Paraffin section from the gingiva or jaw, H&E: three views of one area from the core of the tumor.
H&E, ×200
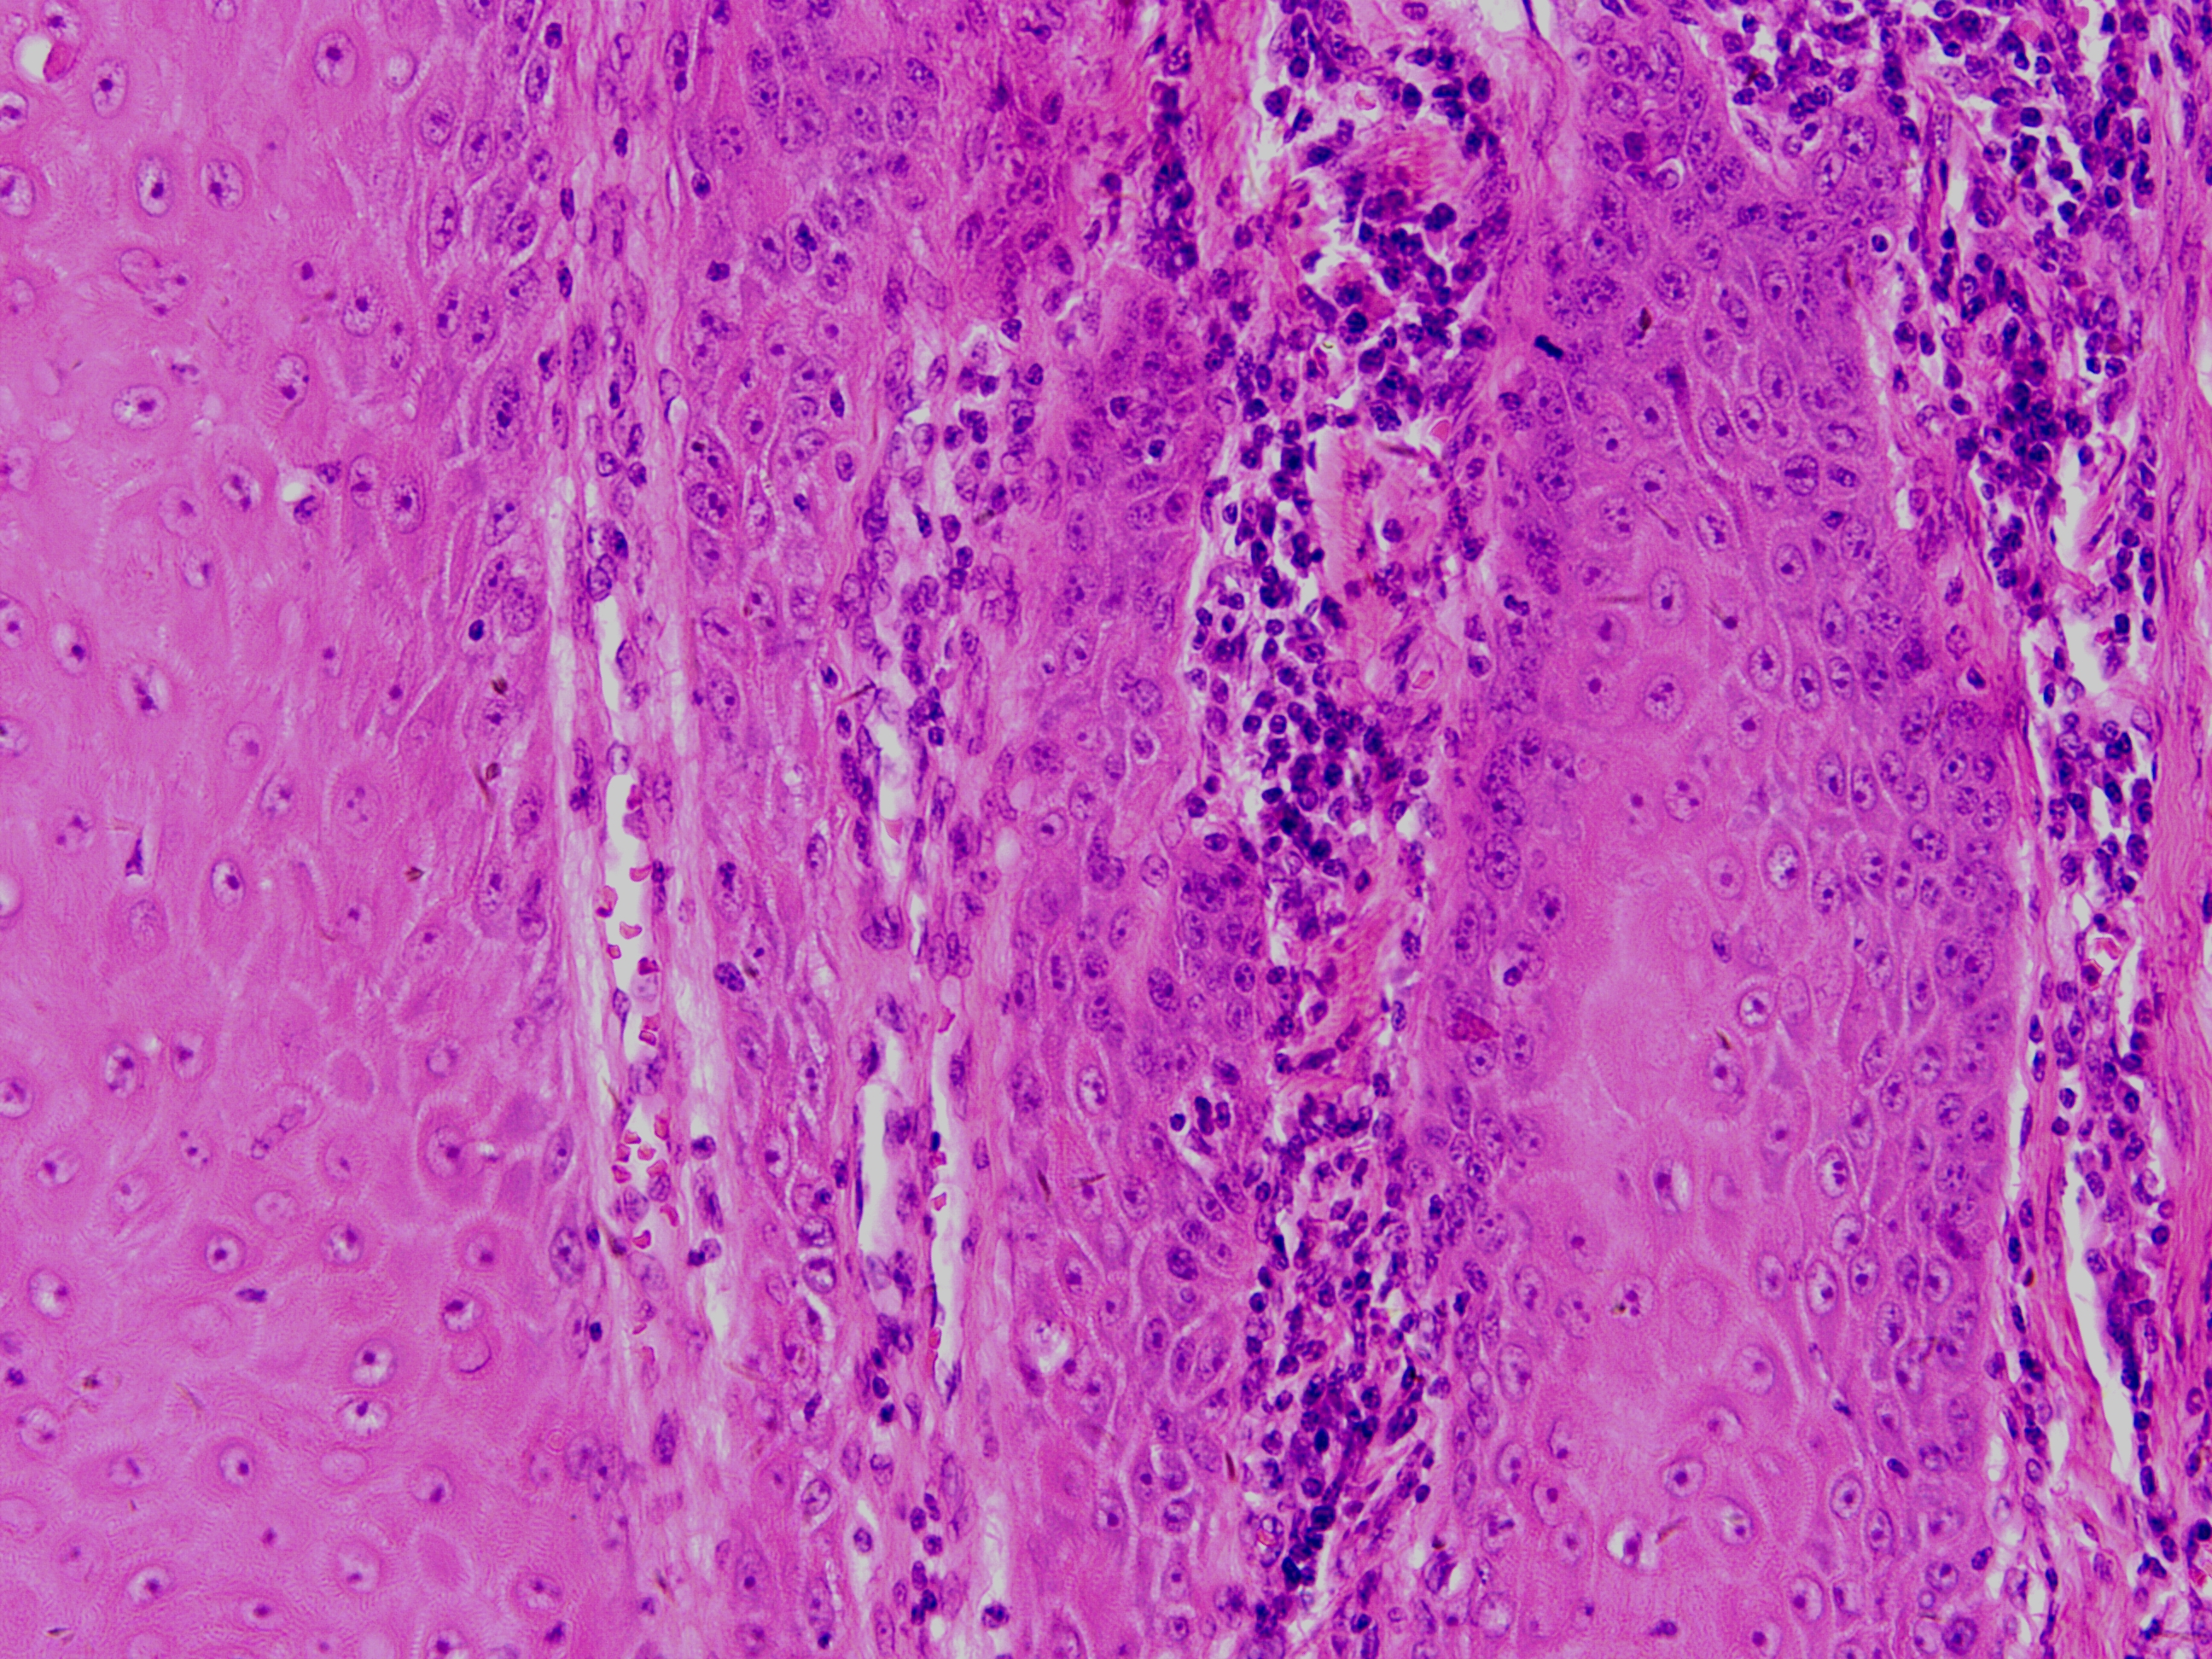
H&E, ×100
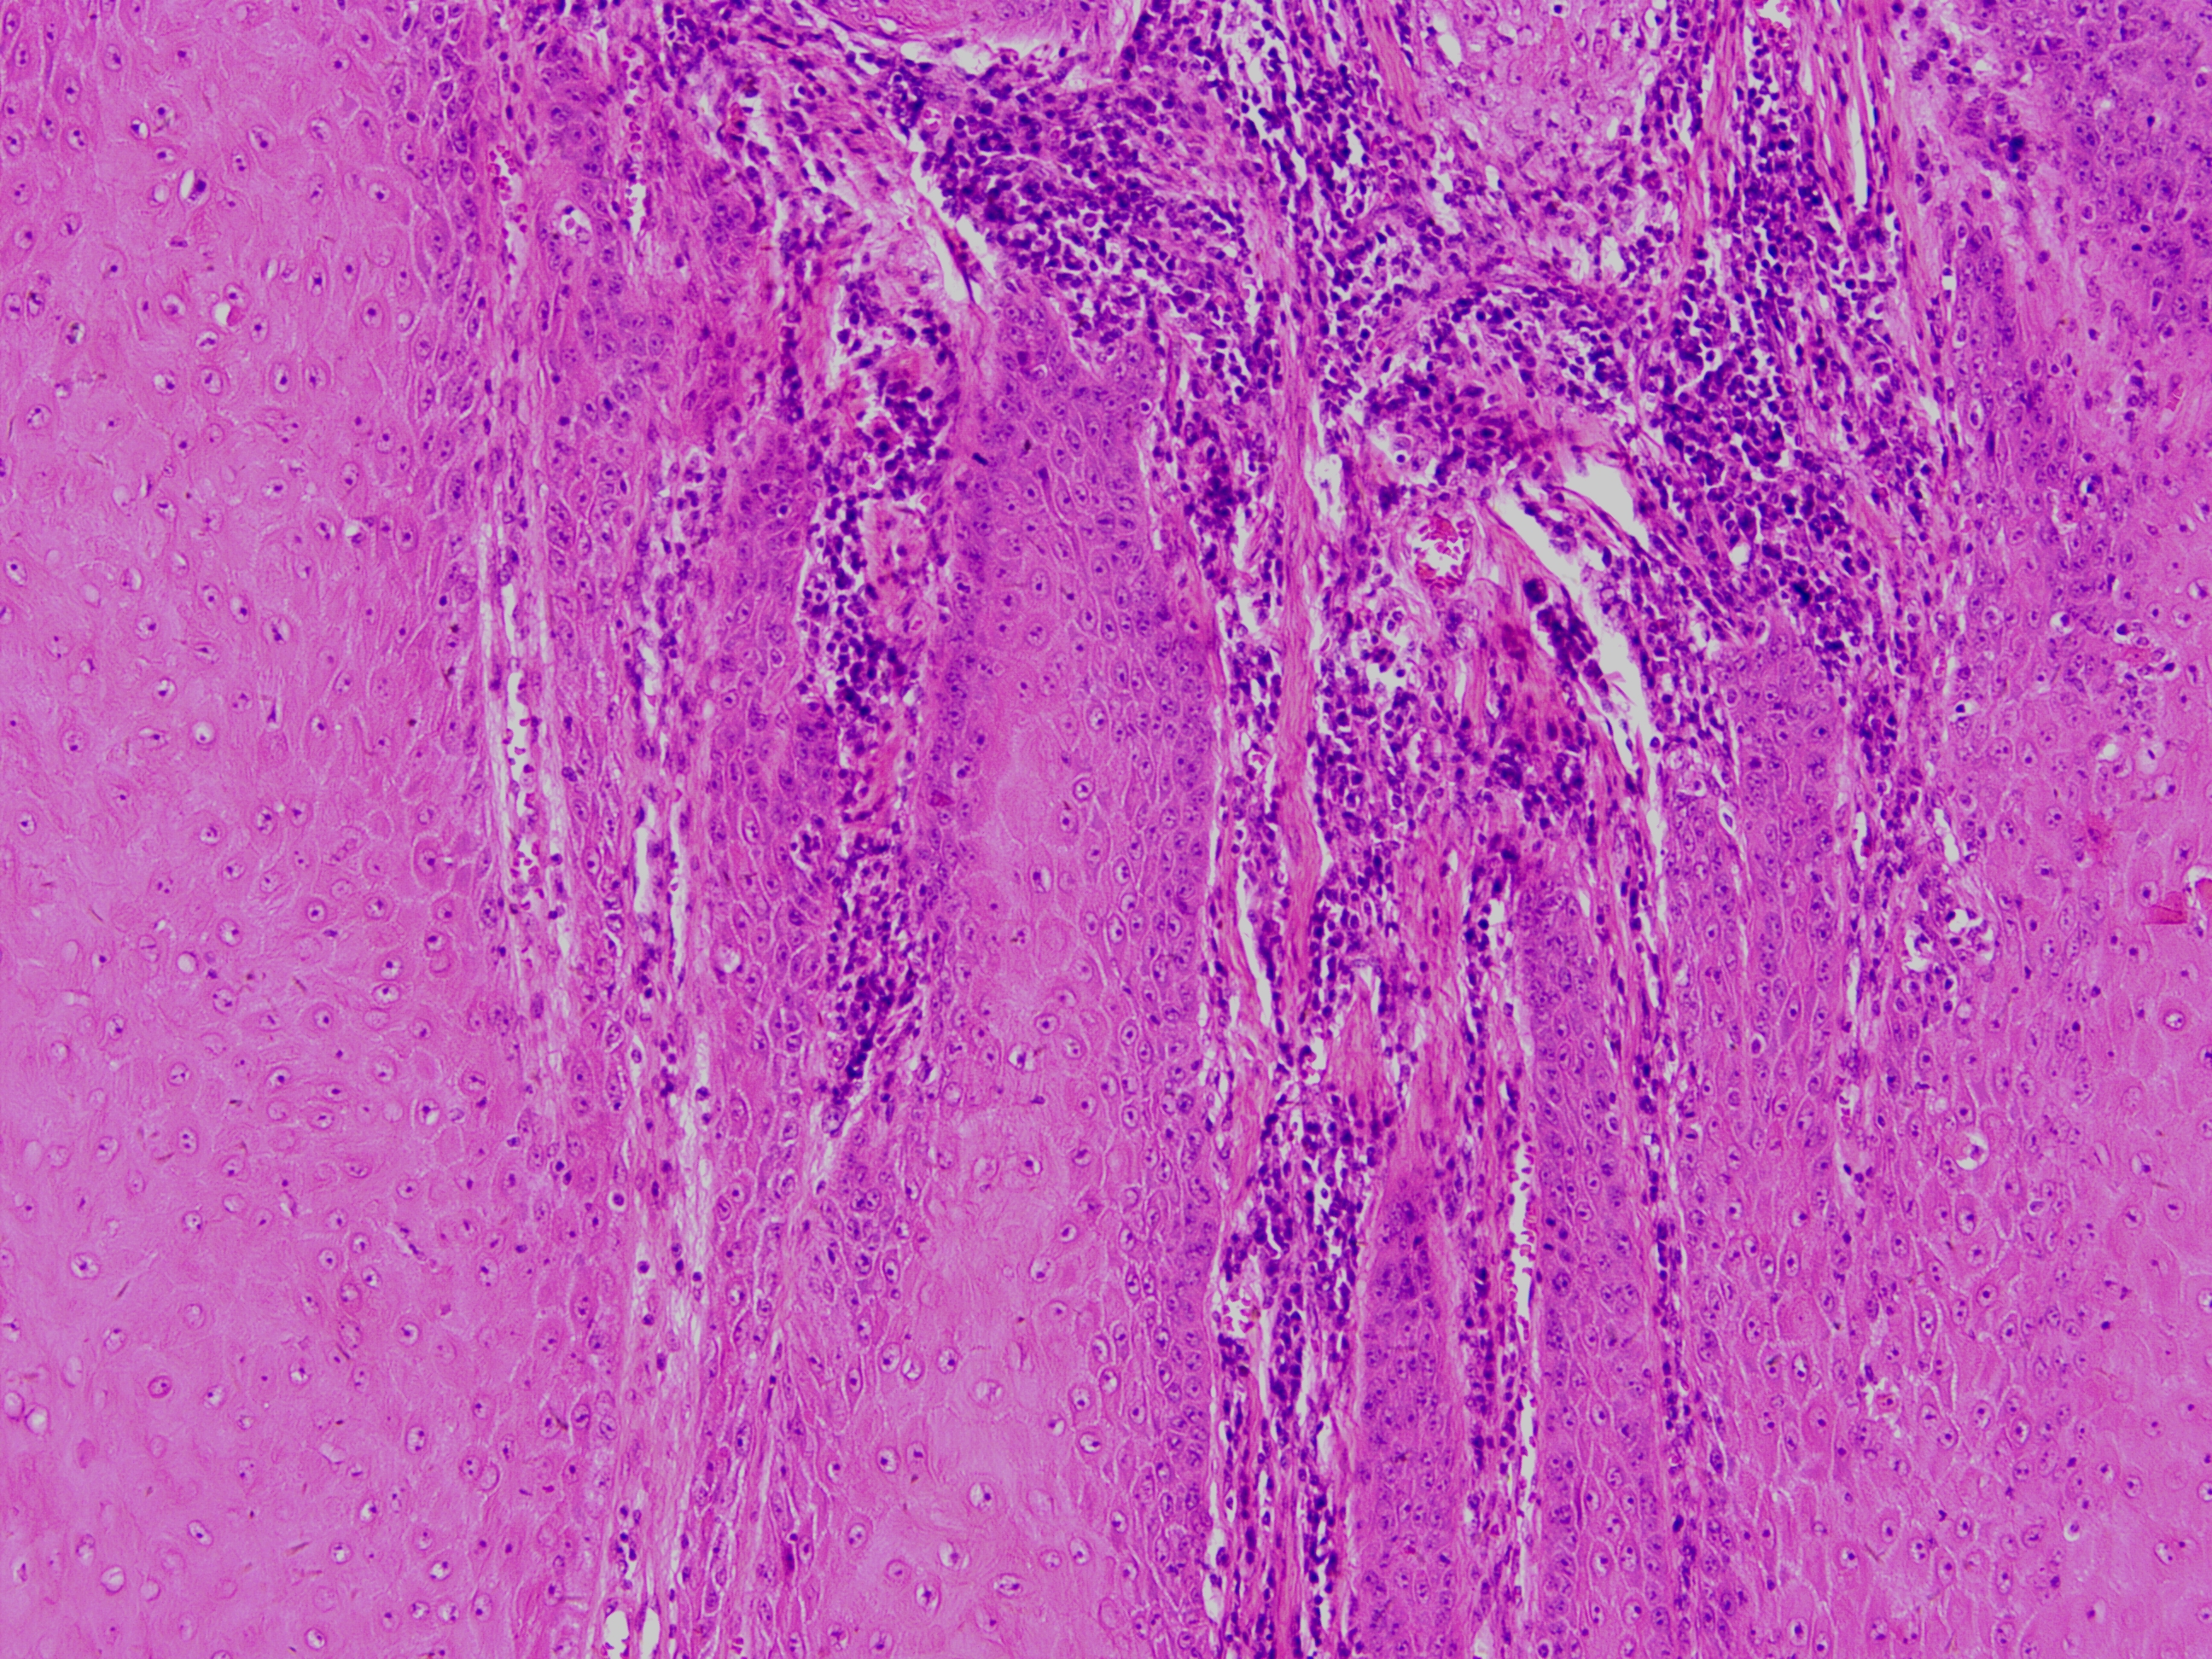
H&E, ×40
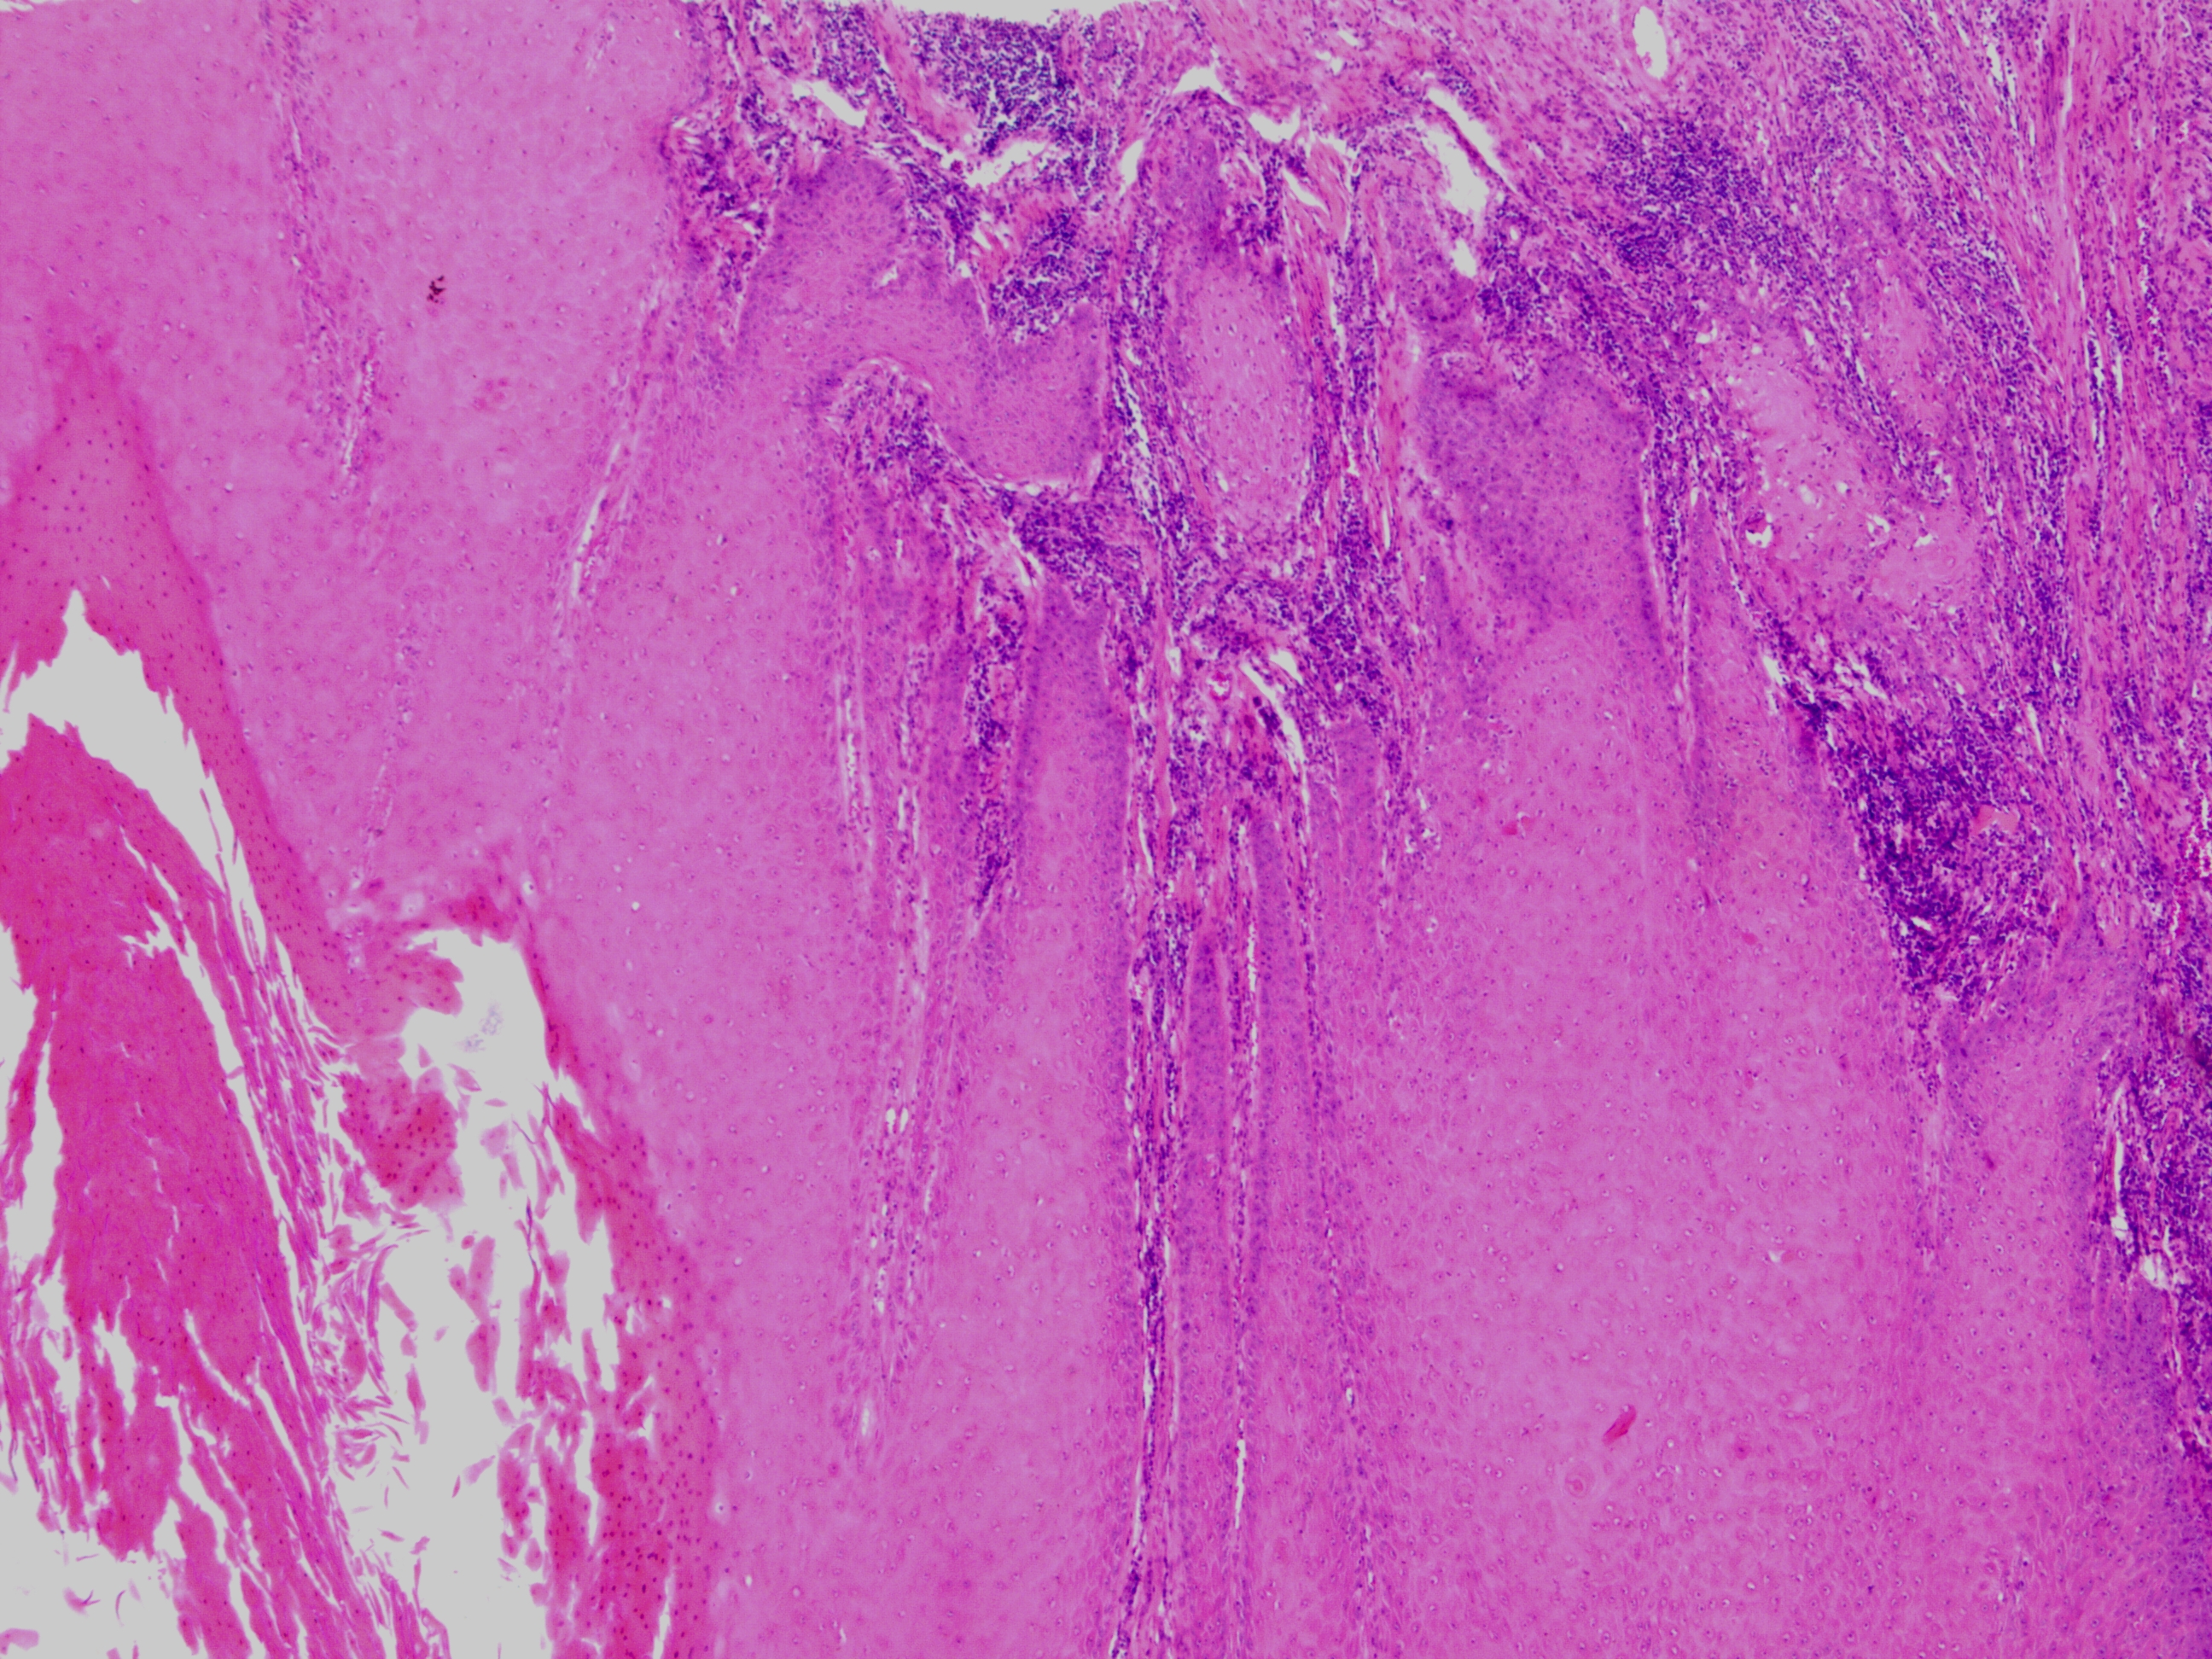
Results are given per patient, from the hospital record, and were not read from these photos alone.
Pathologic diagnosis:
Well differentiated squamous cell carcinoma of the gingiva or jaw.
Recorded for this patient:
The record does not list perineural invasion, intravascular tumor emboli or regional lymph node metastasis. The surgical margin was negative.